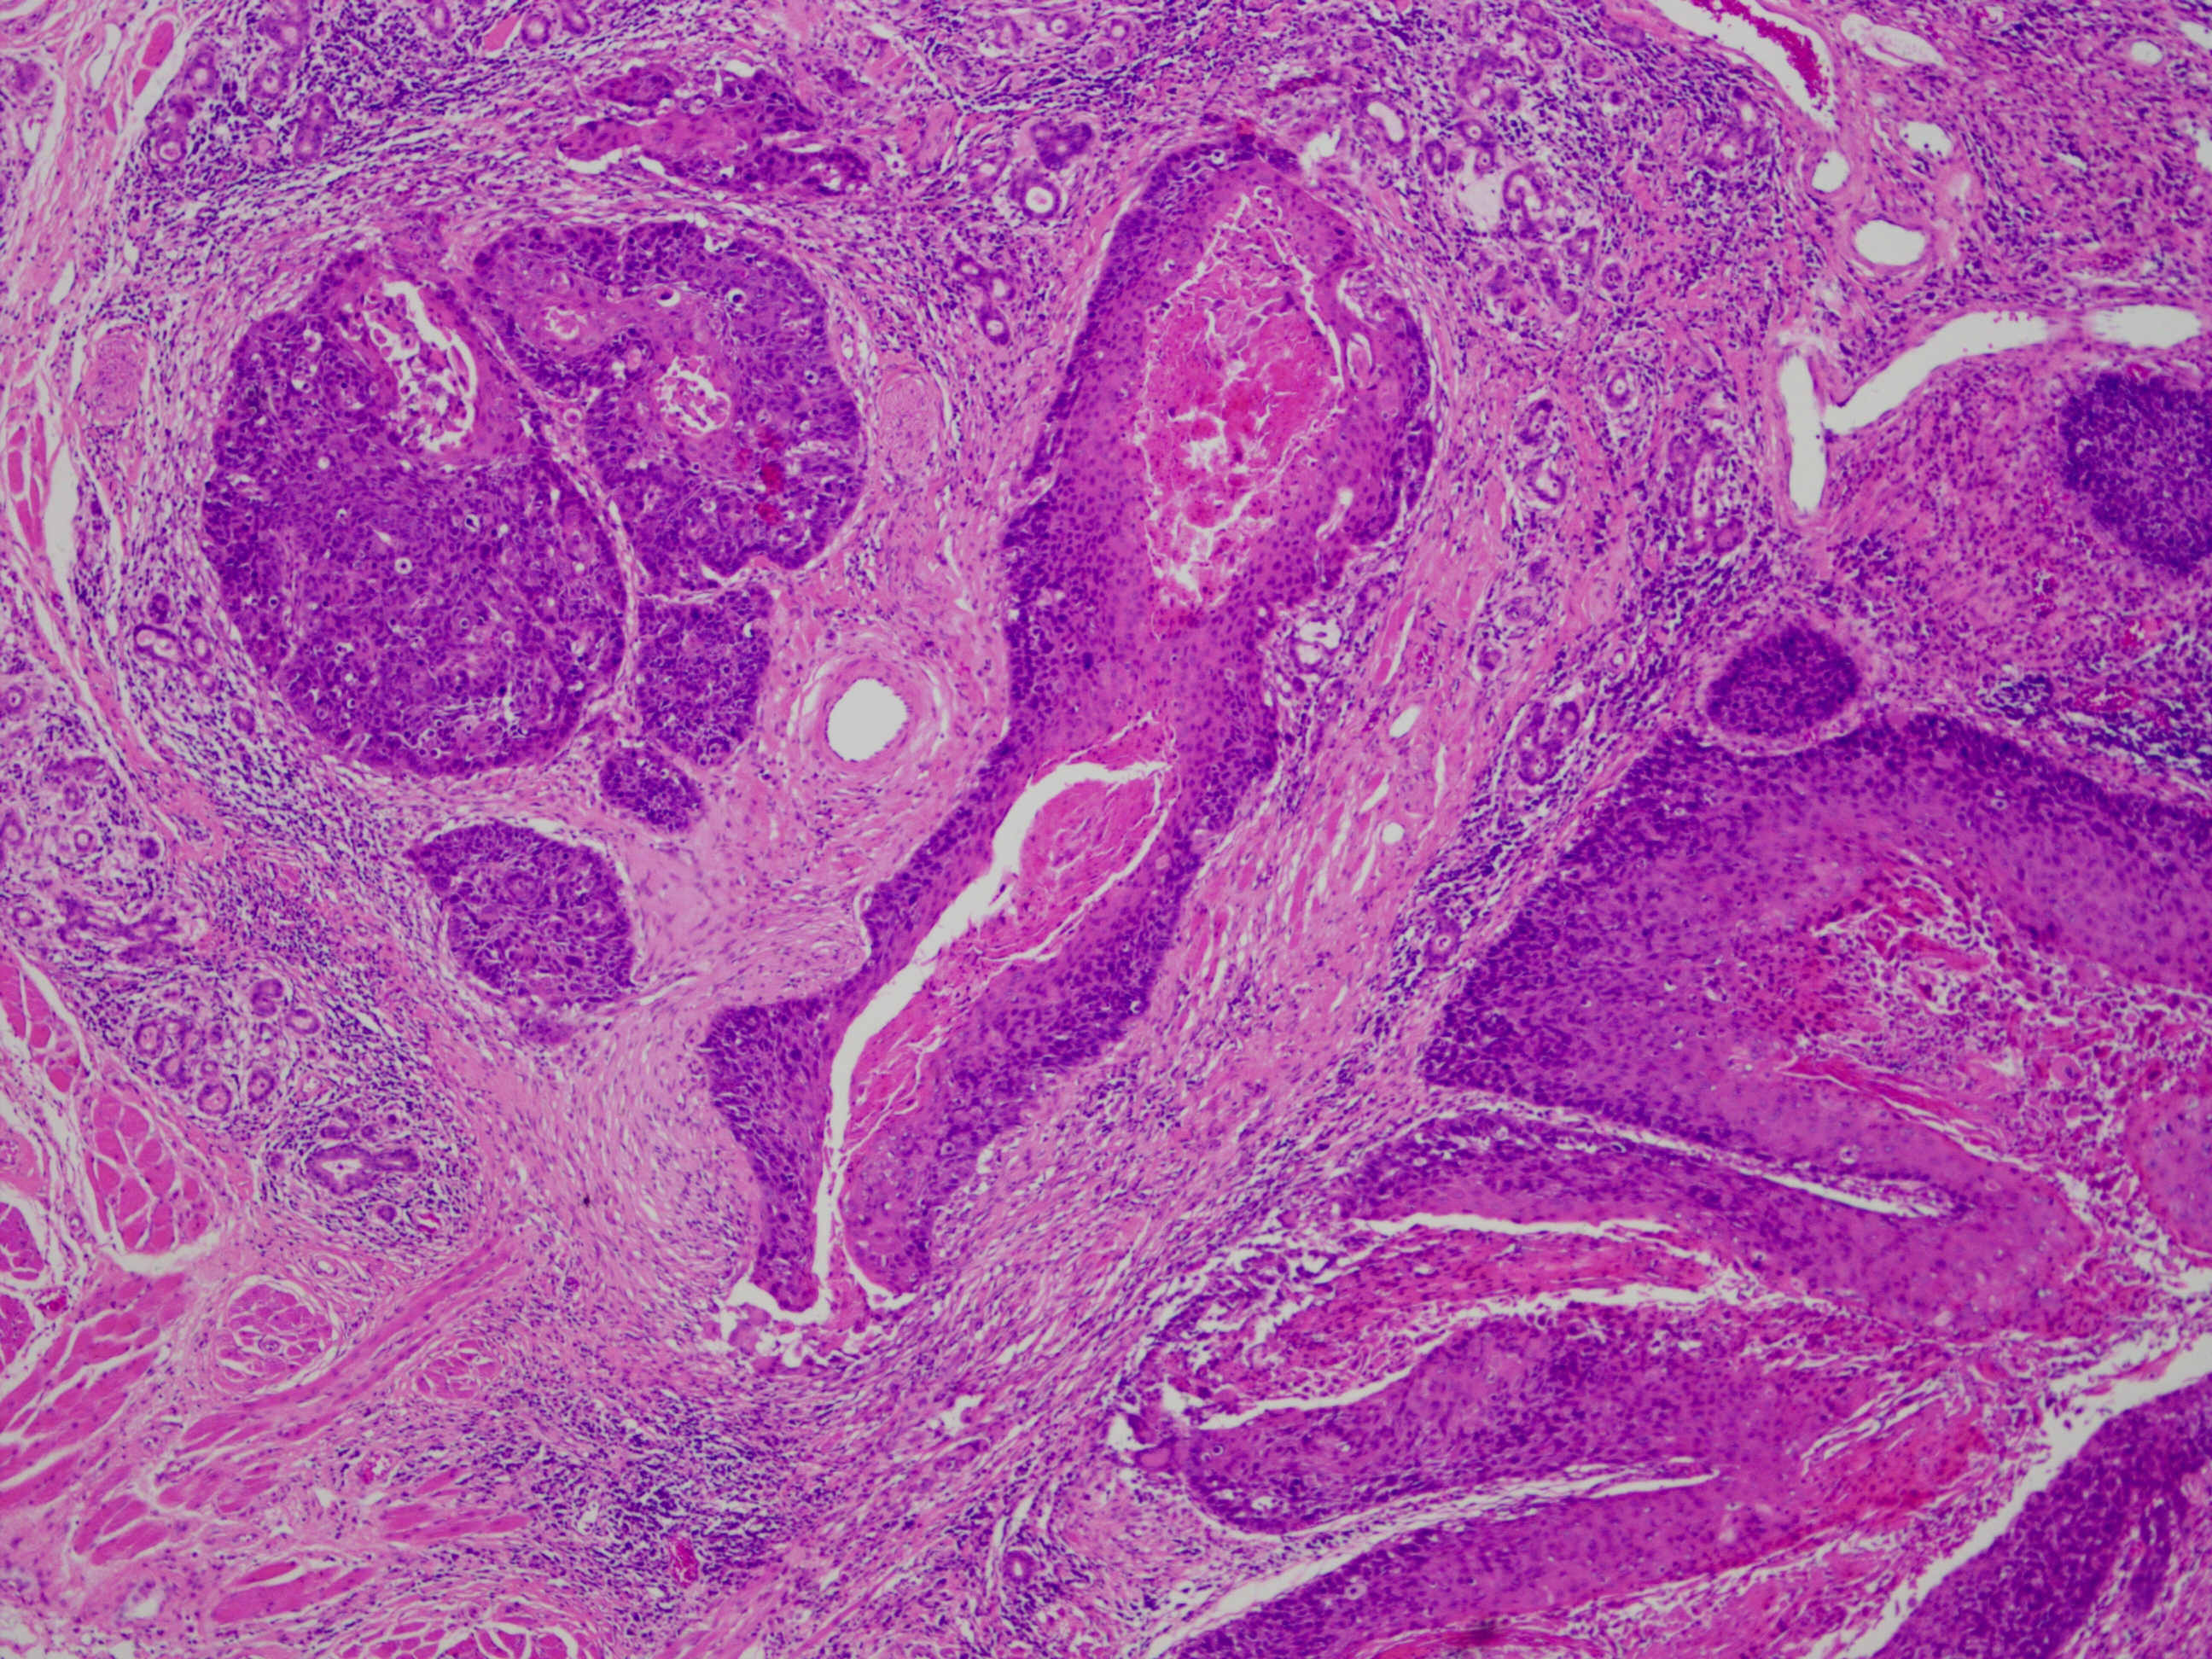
View 1: ×40.
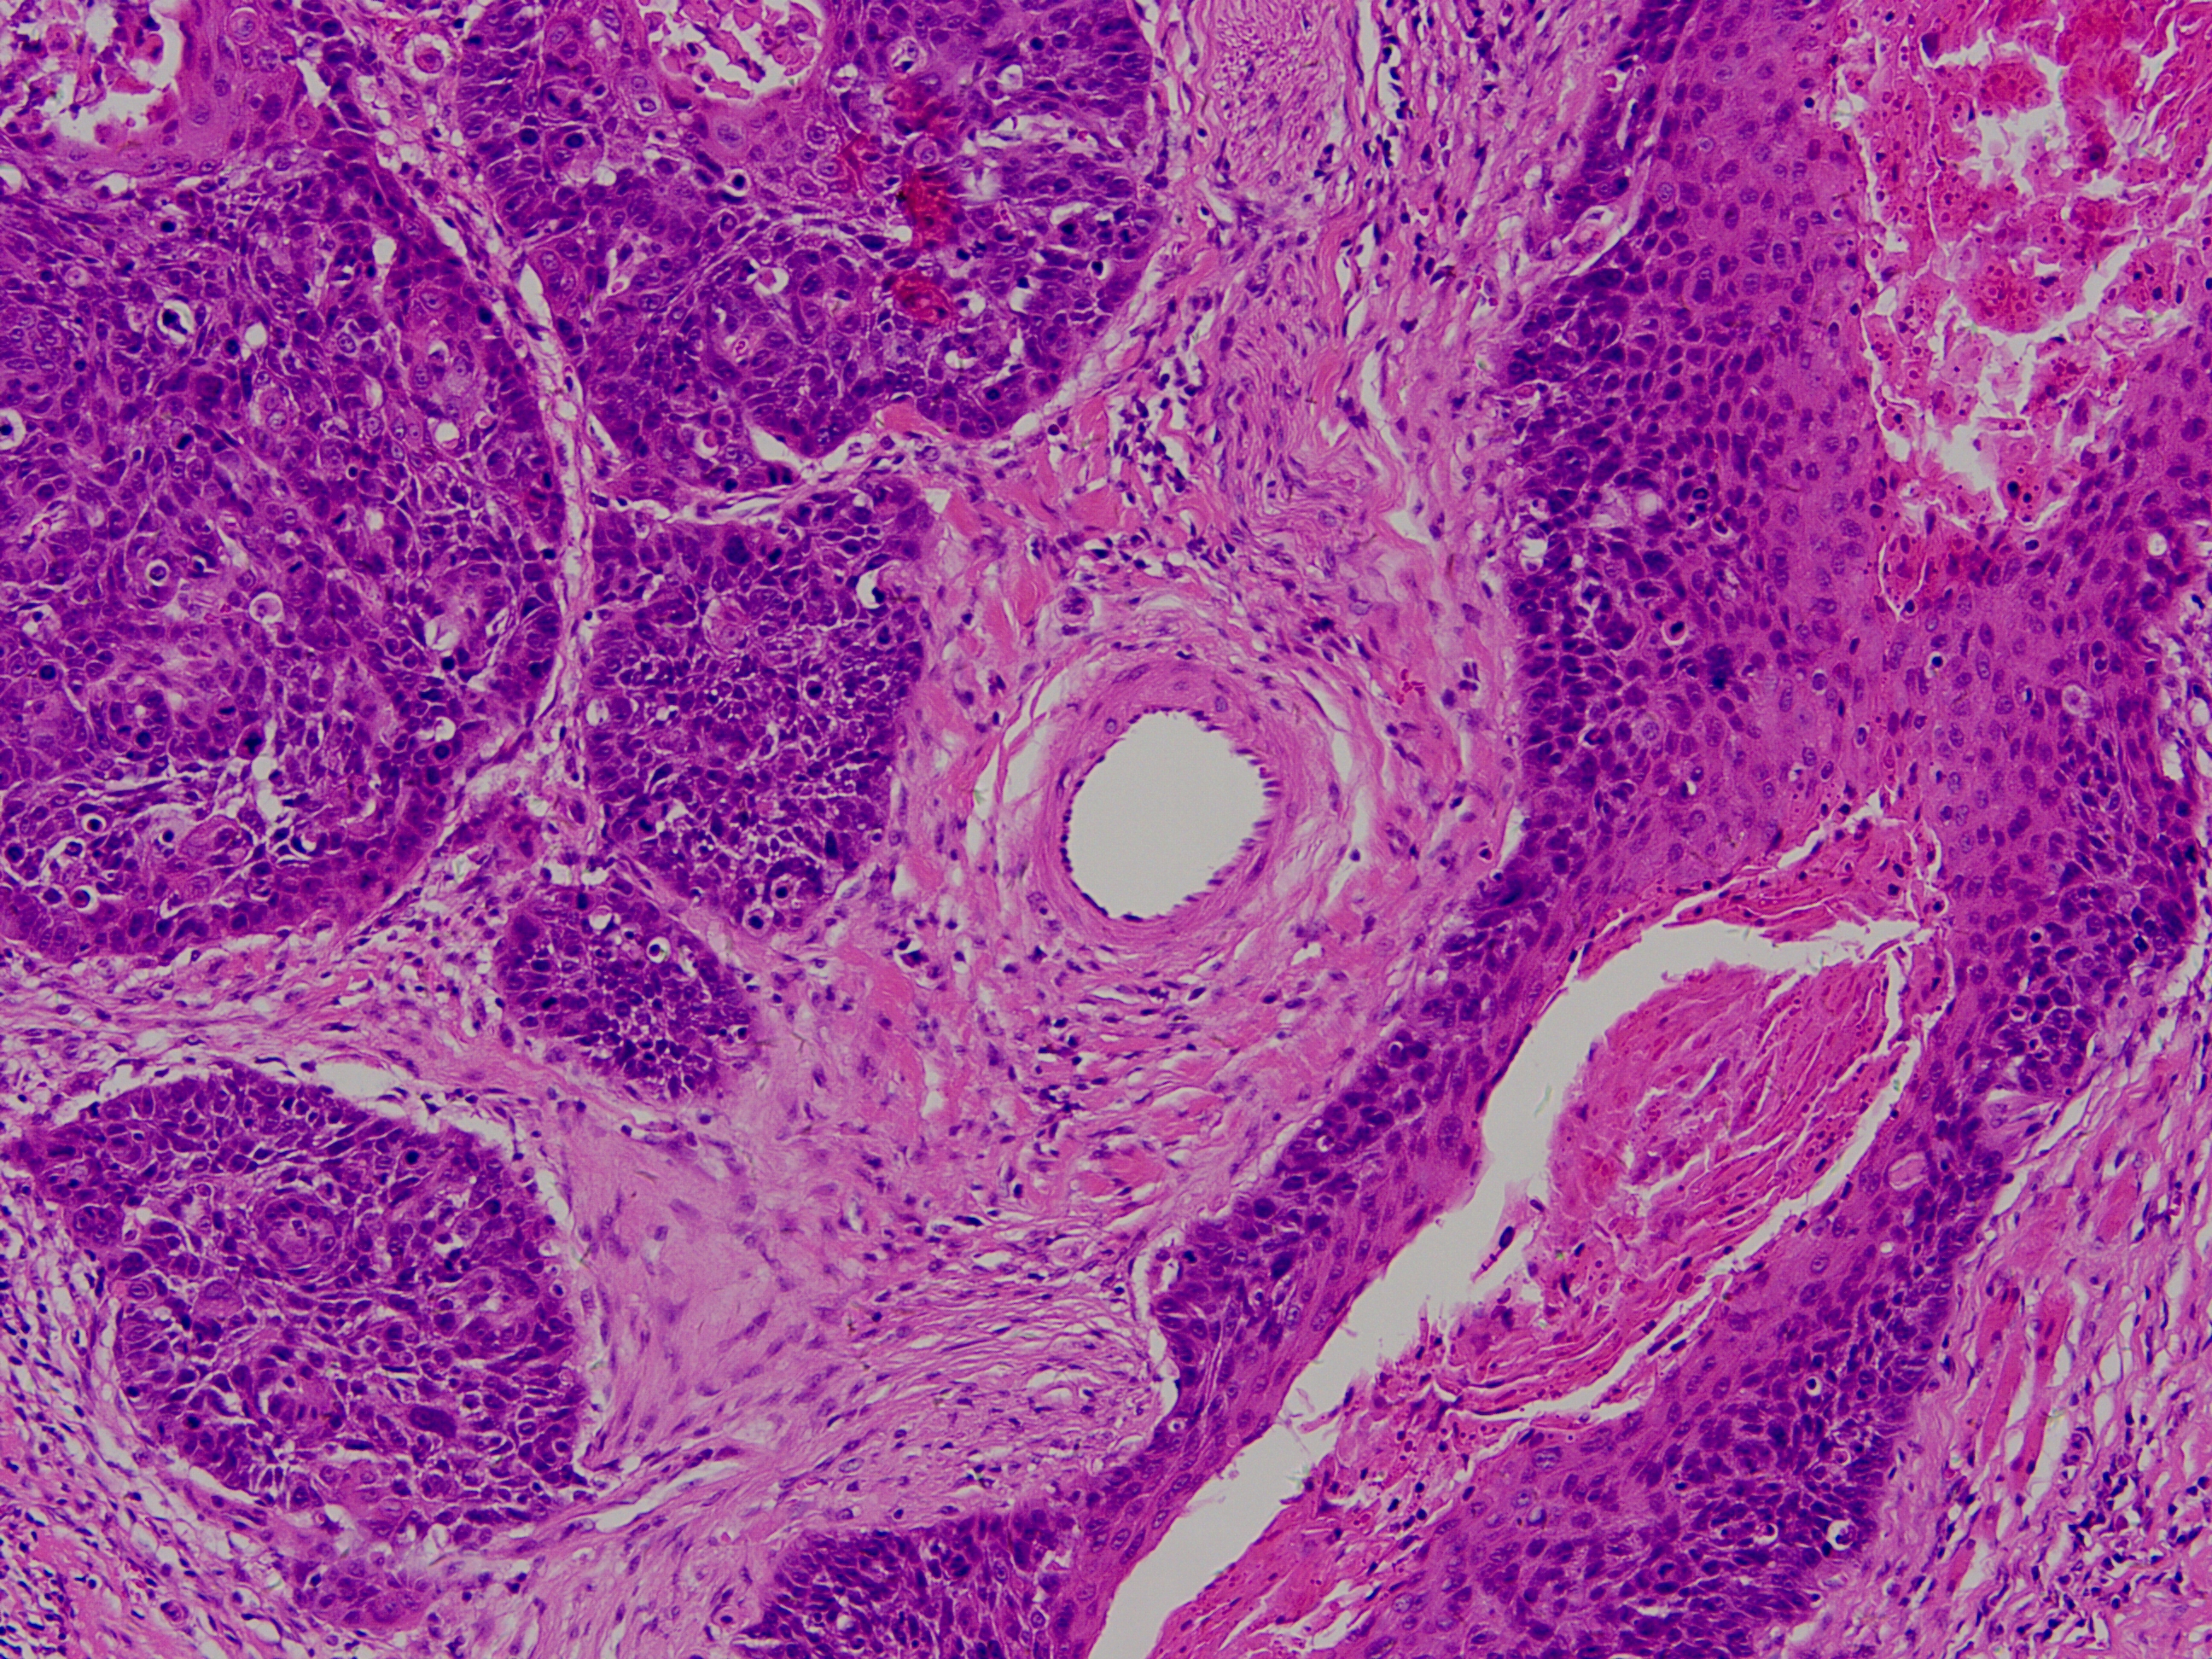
View 2: ×100.
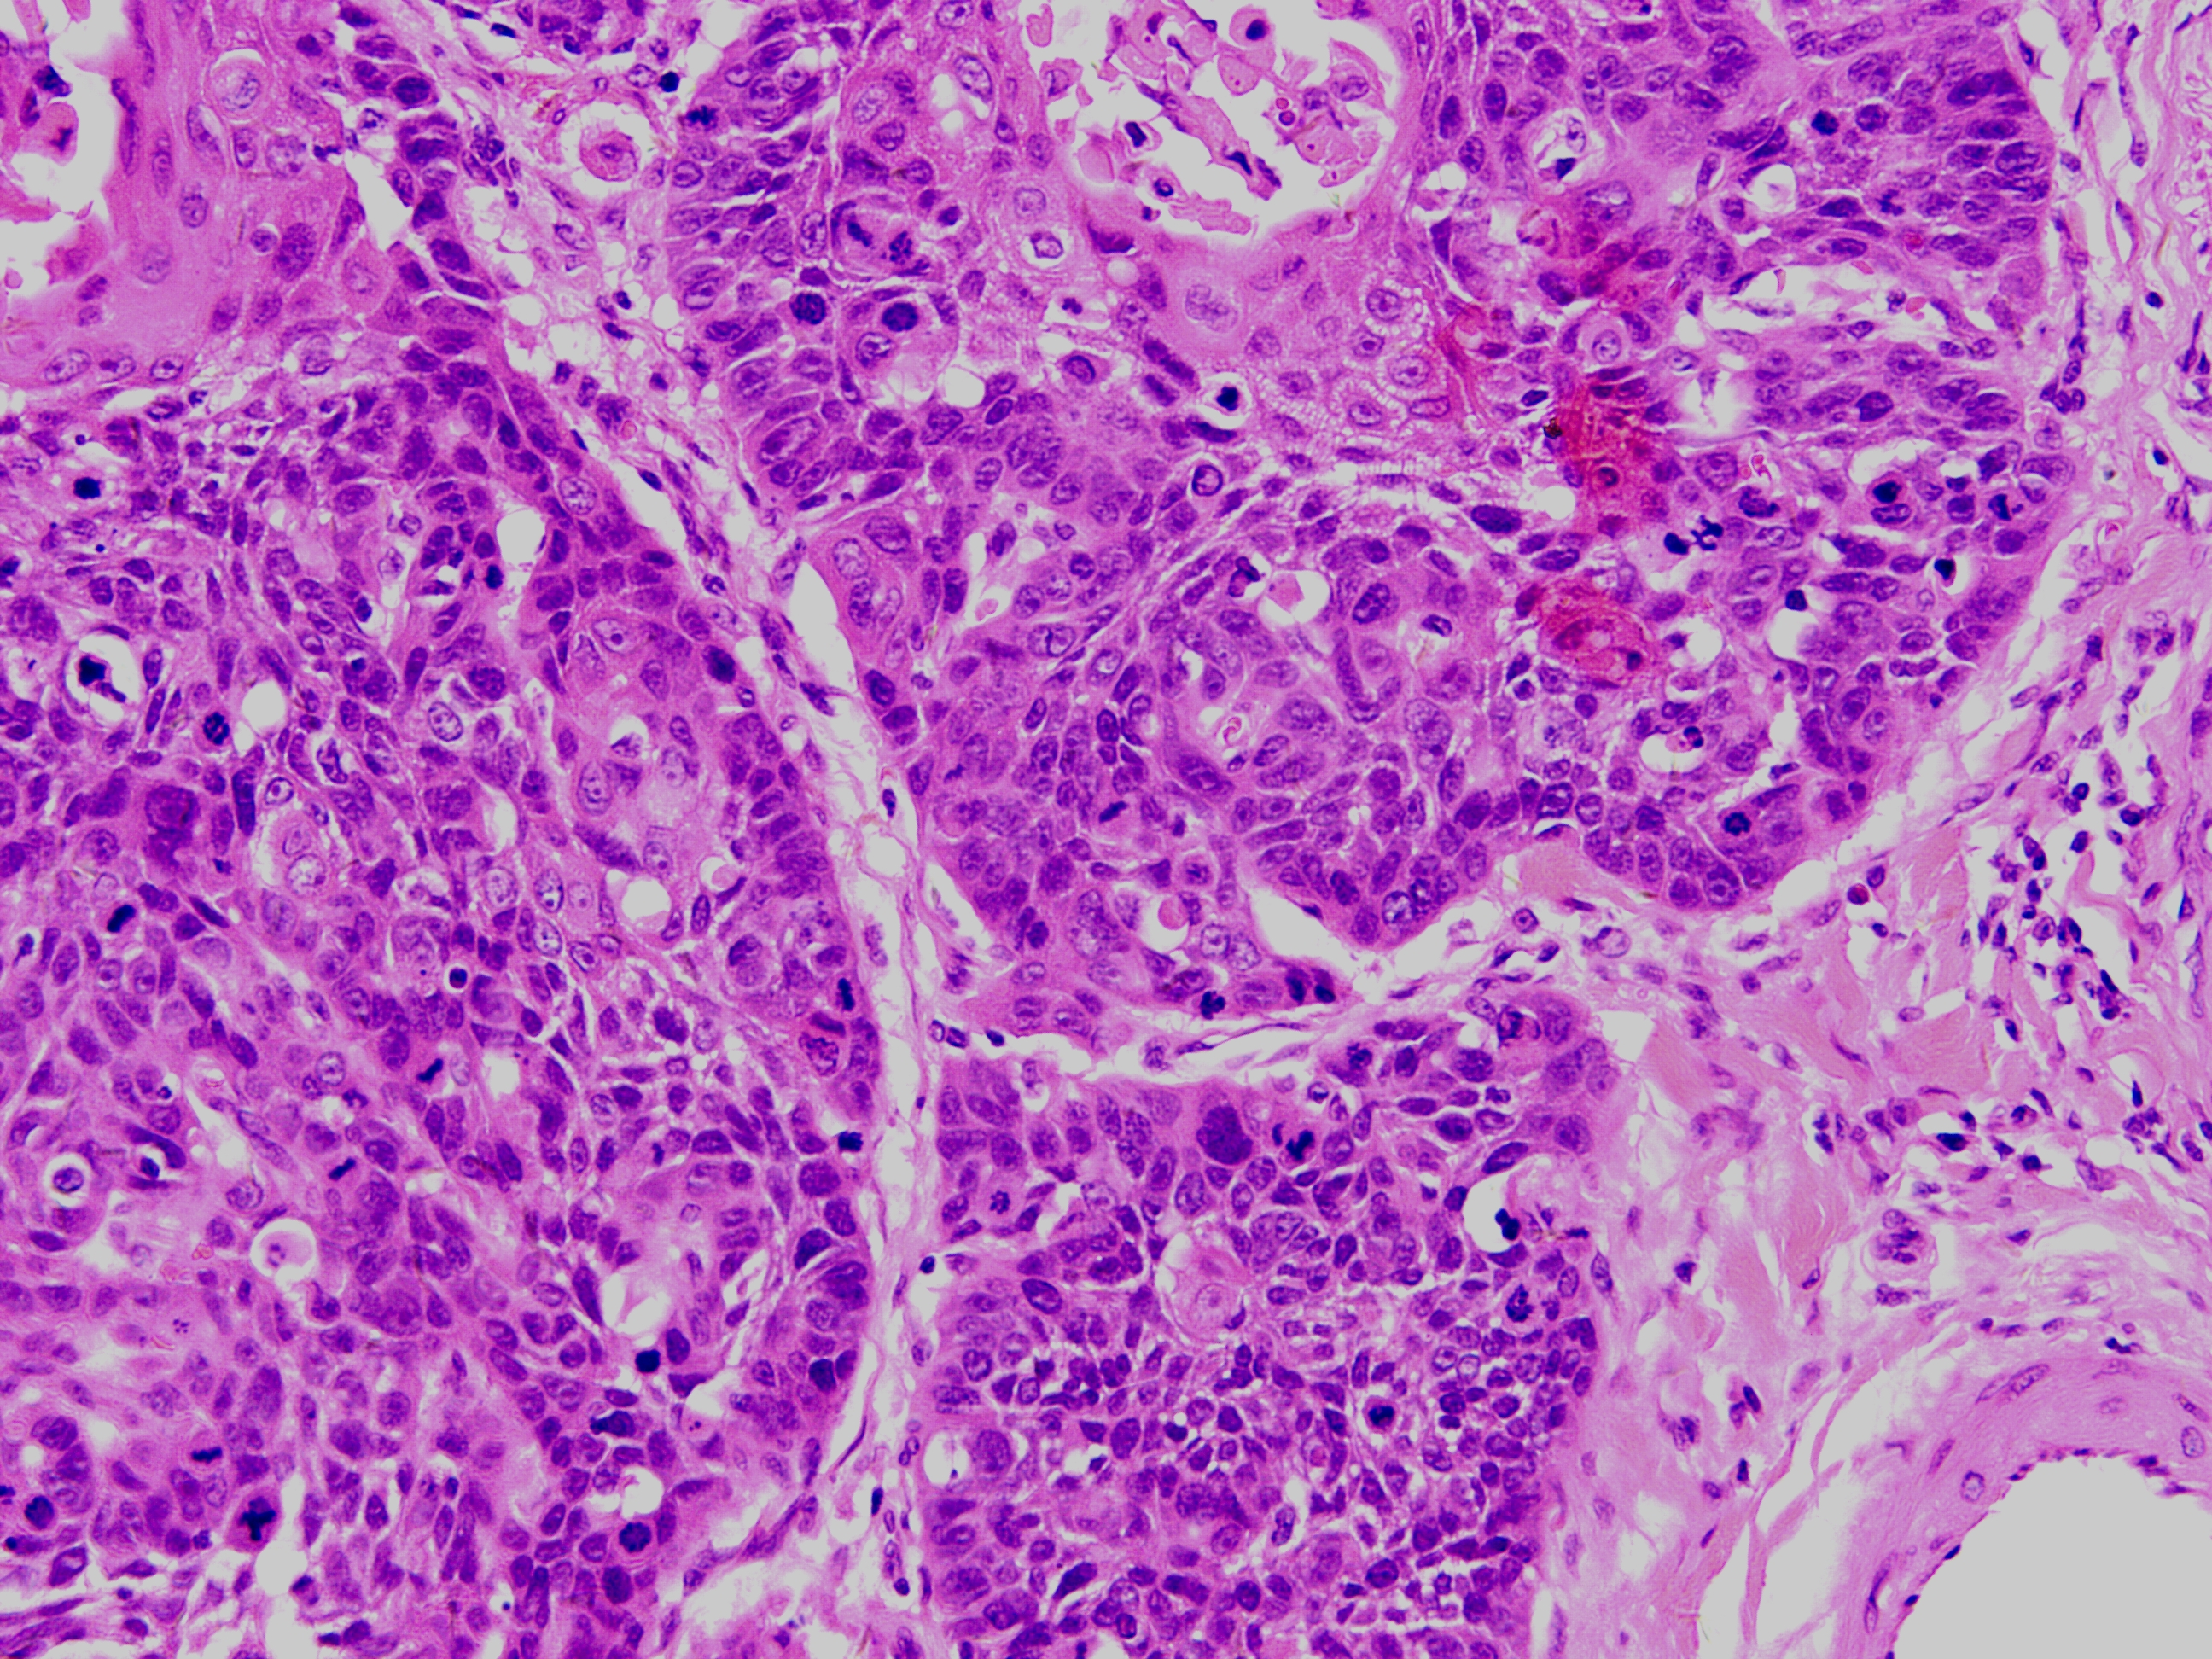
View 3: ×200.
Light microscopy, hematoxylin and eosin stain, tissue from the floor of the mouth. In view is the tumor core.
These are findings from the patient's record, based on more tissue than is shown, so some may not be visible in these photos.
The recorded diagnosis is moderately differentiated squamous cell carcinoma (G2). The patient's record lists regional lymph node metastasis. The record does not list perineural invasion or intravascular tumor emboli. The record gives the resection margin as clear of tumor.